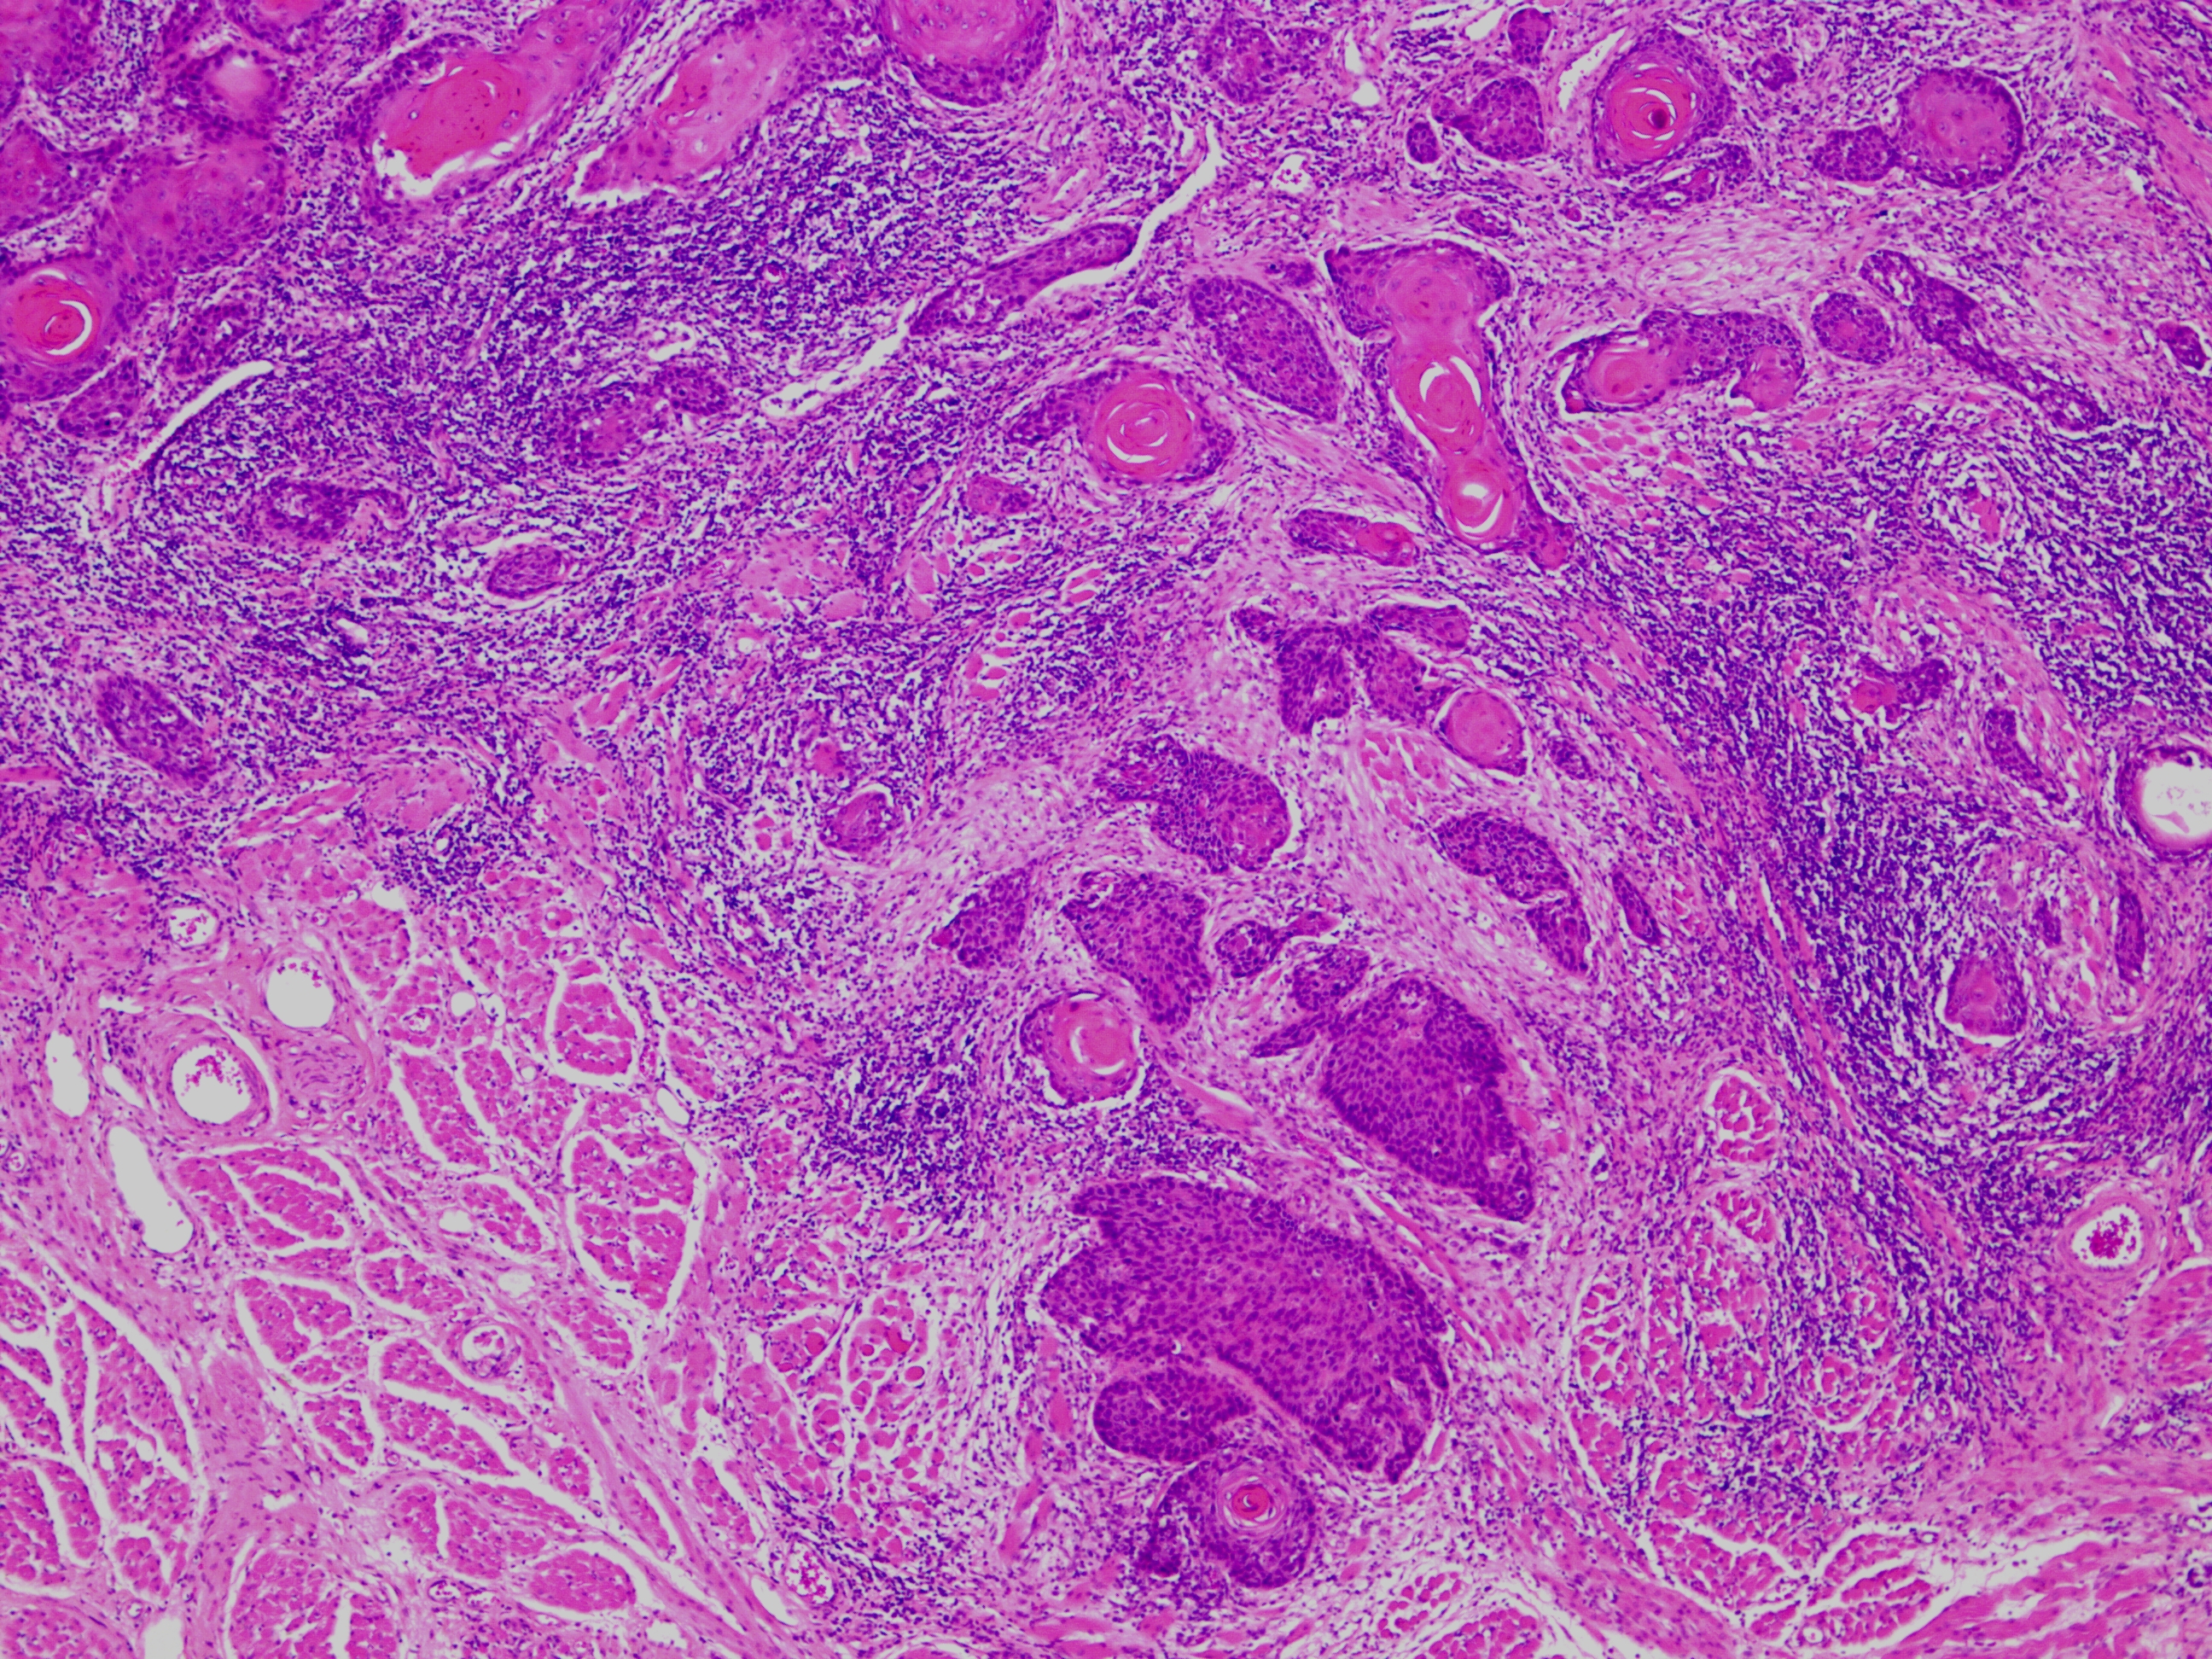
Image 1: H&E stain, total magnification 40×.
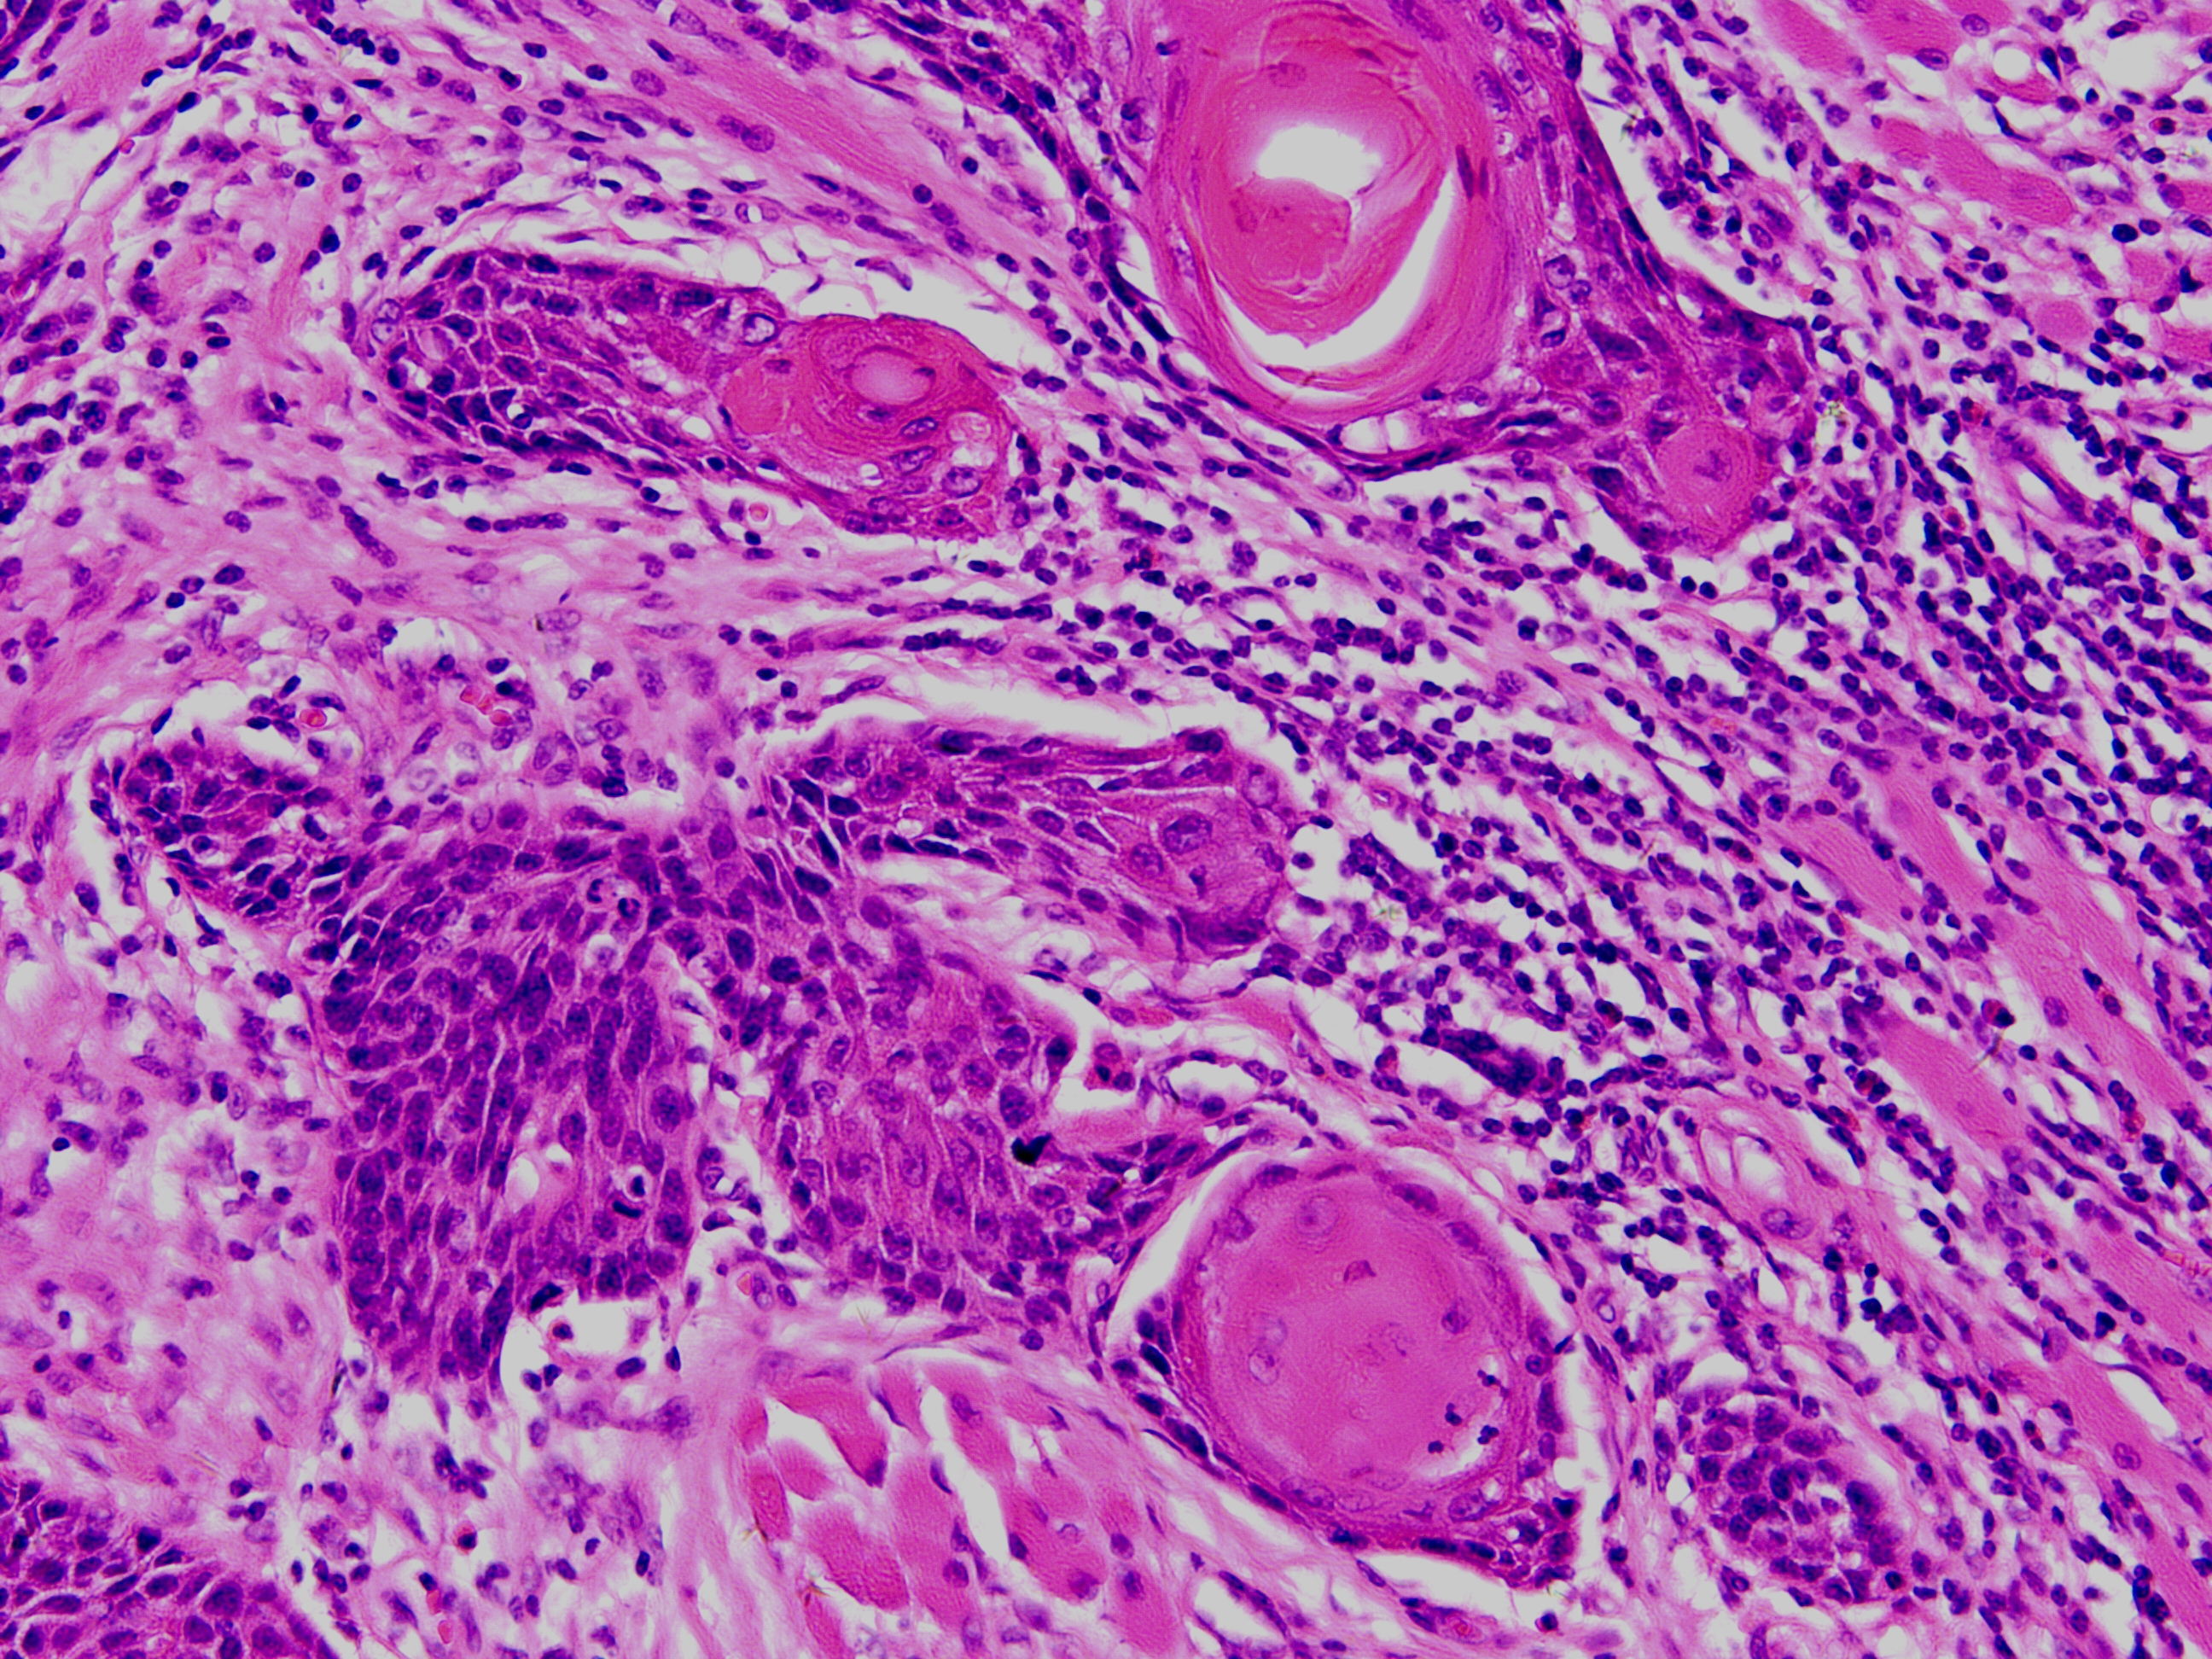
Image 2: H&E stain, total magnification 200×.
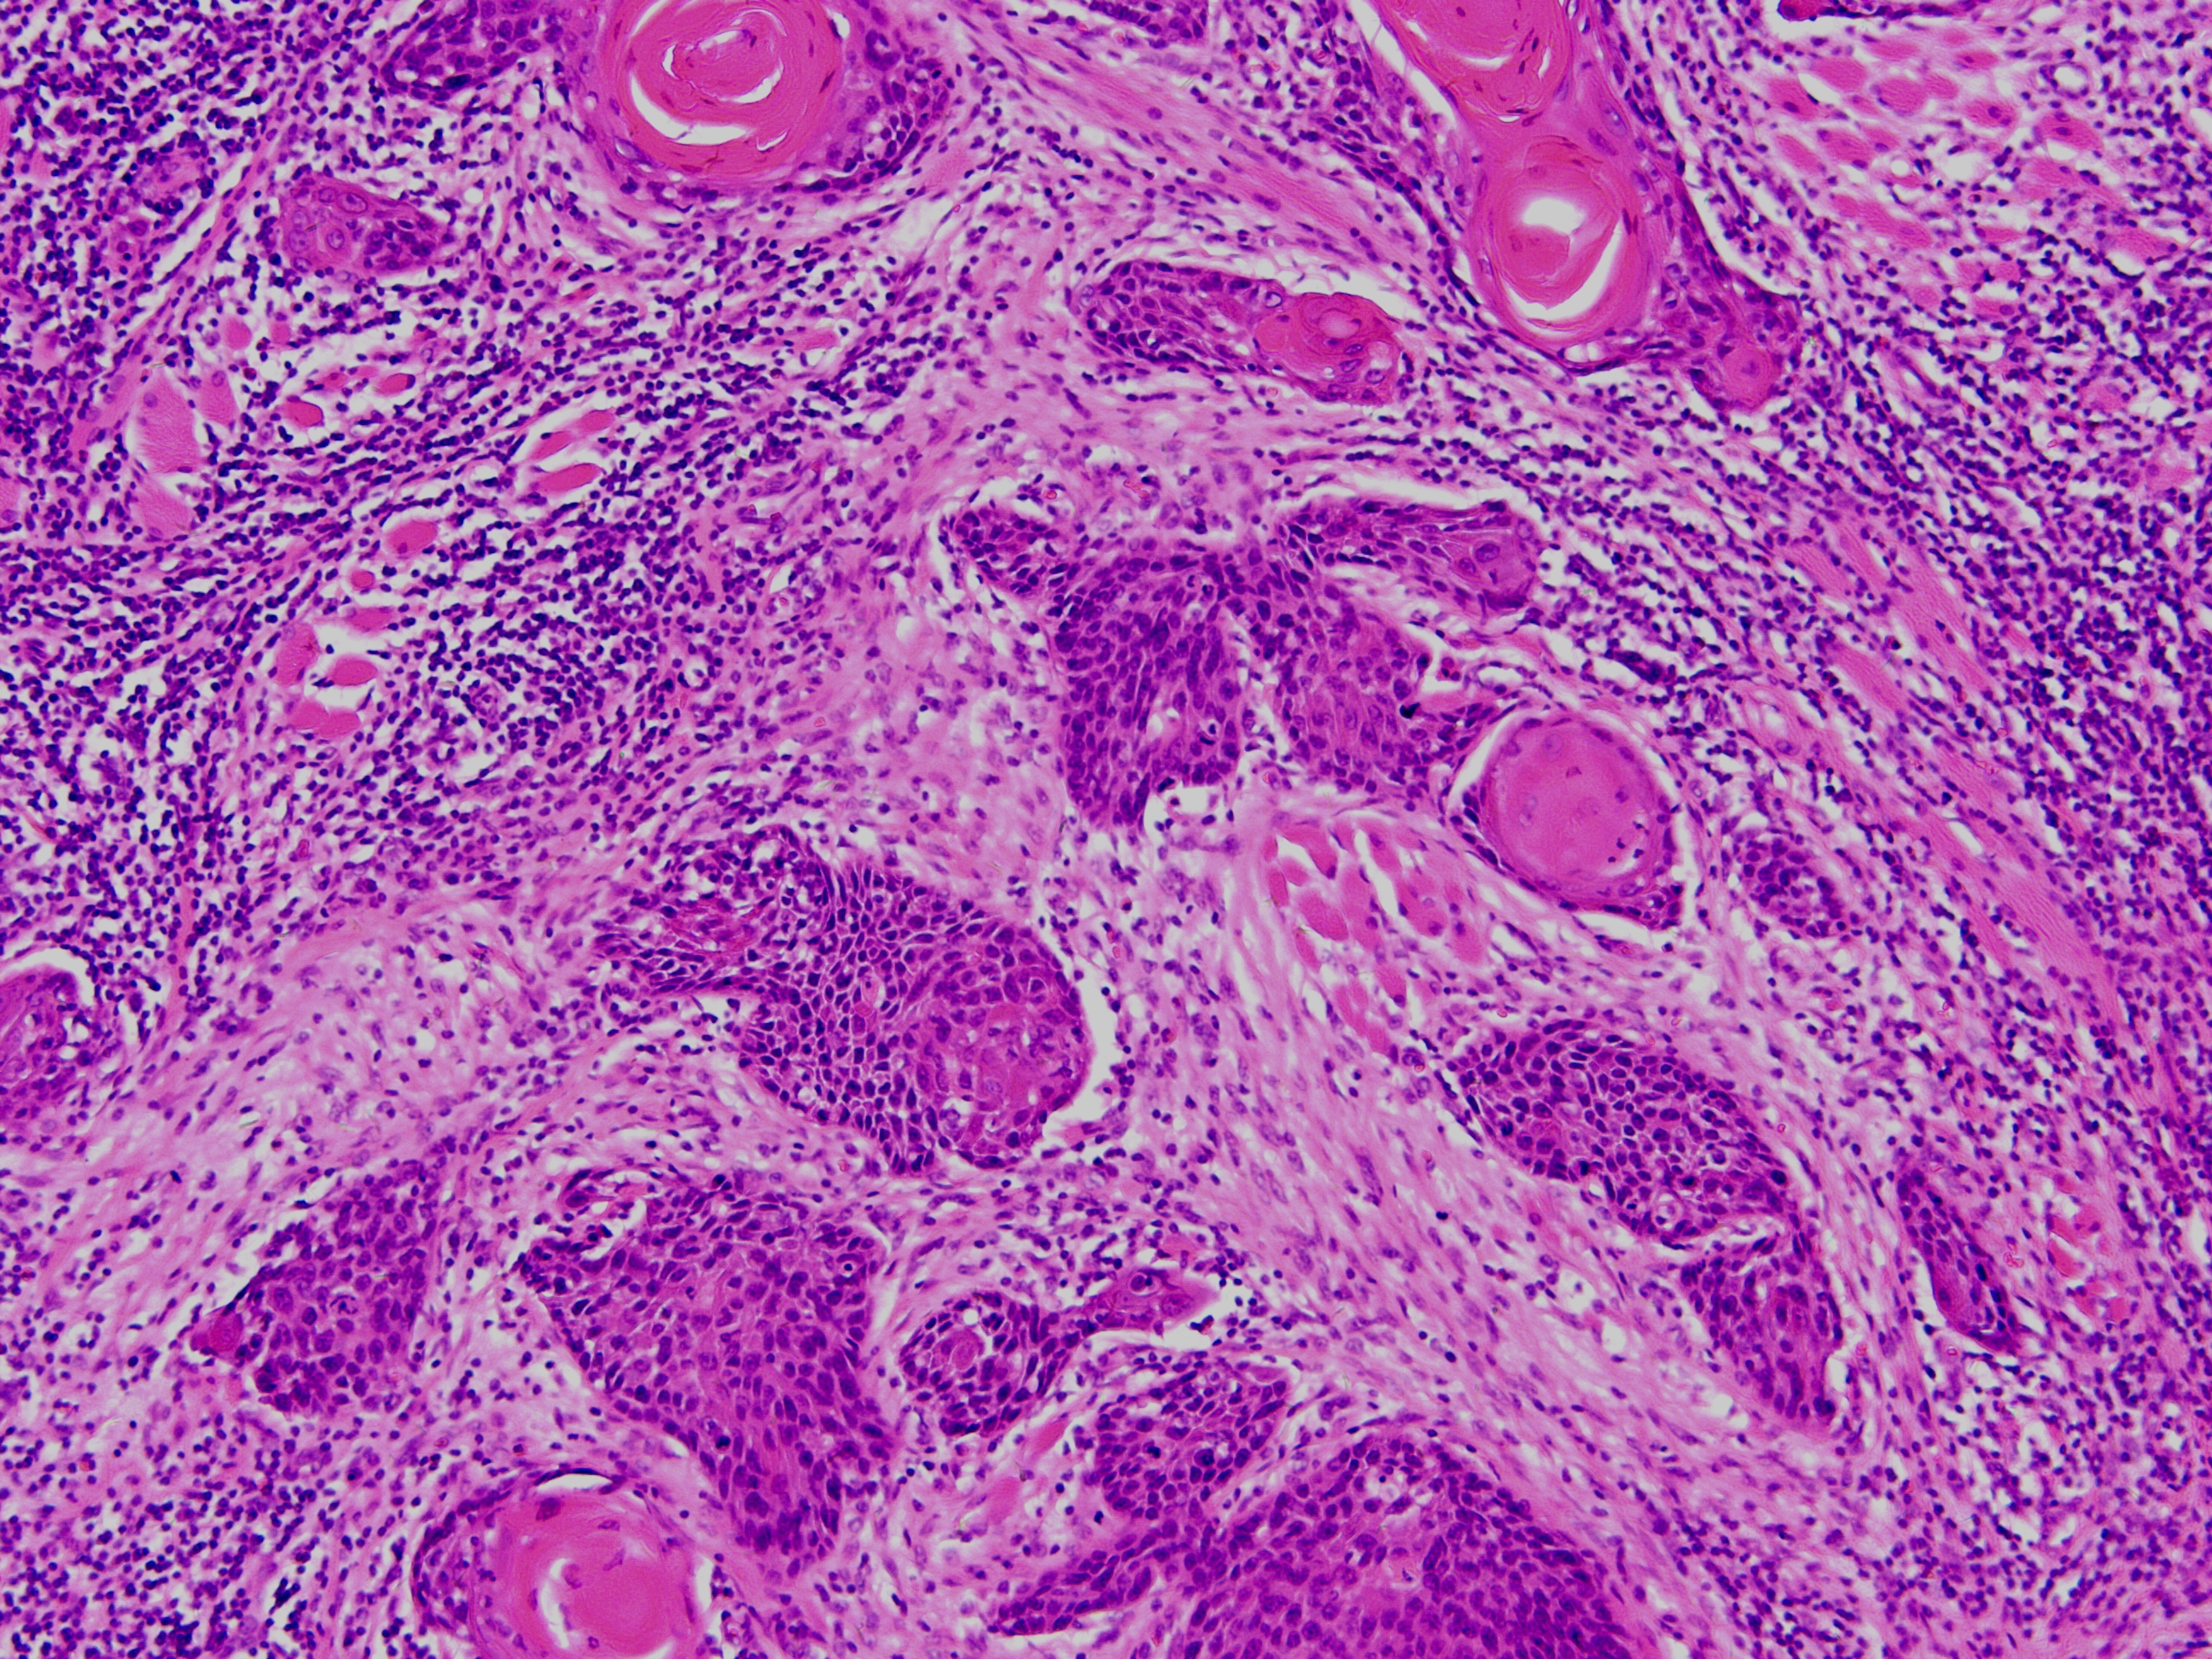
Image 3: H&E stain, total magnification 100×.
Three views of one area: a lesion removed from the tongue, stained with H&E, showing the center of the lesion.
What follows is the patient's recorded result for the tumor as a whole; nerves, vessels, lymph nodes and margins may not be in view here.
The recorded diagnosis is squamous cell carcinoma, moderately differentiated. The record does not list perineural invasion (PNI), intravascular tumor emboli or regional lymph node metastasis. The record gives the resection margin as negative.